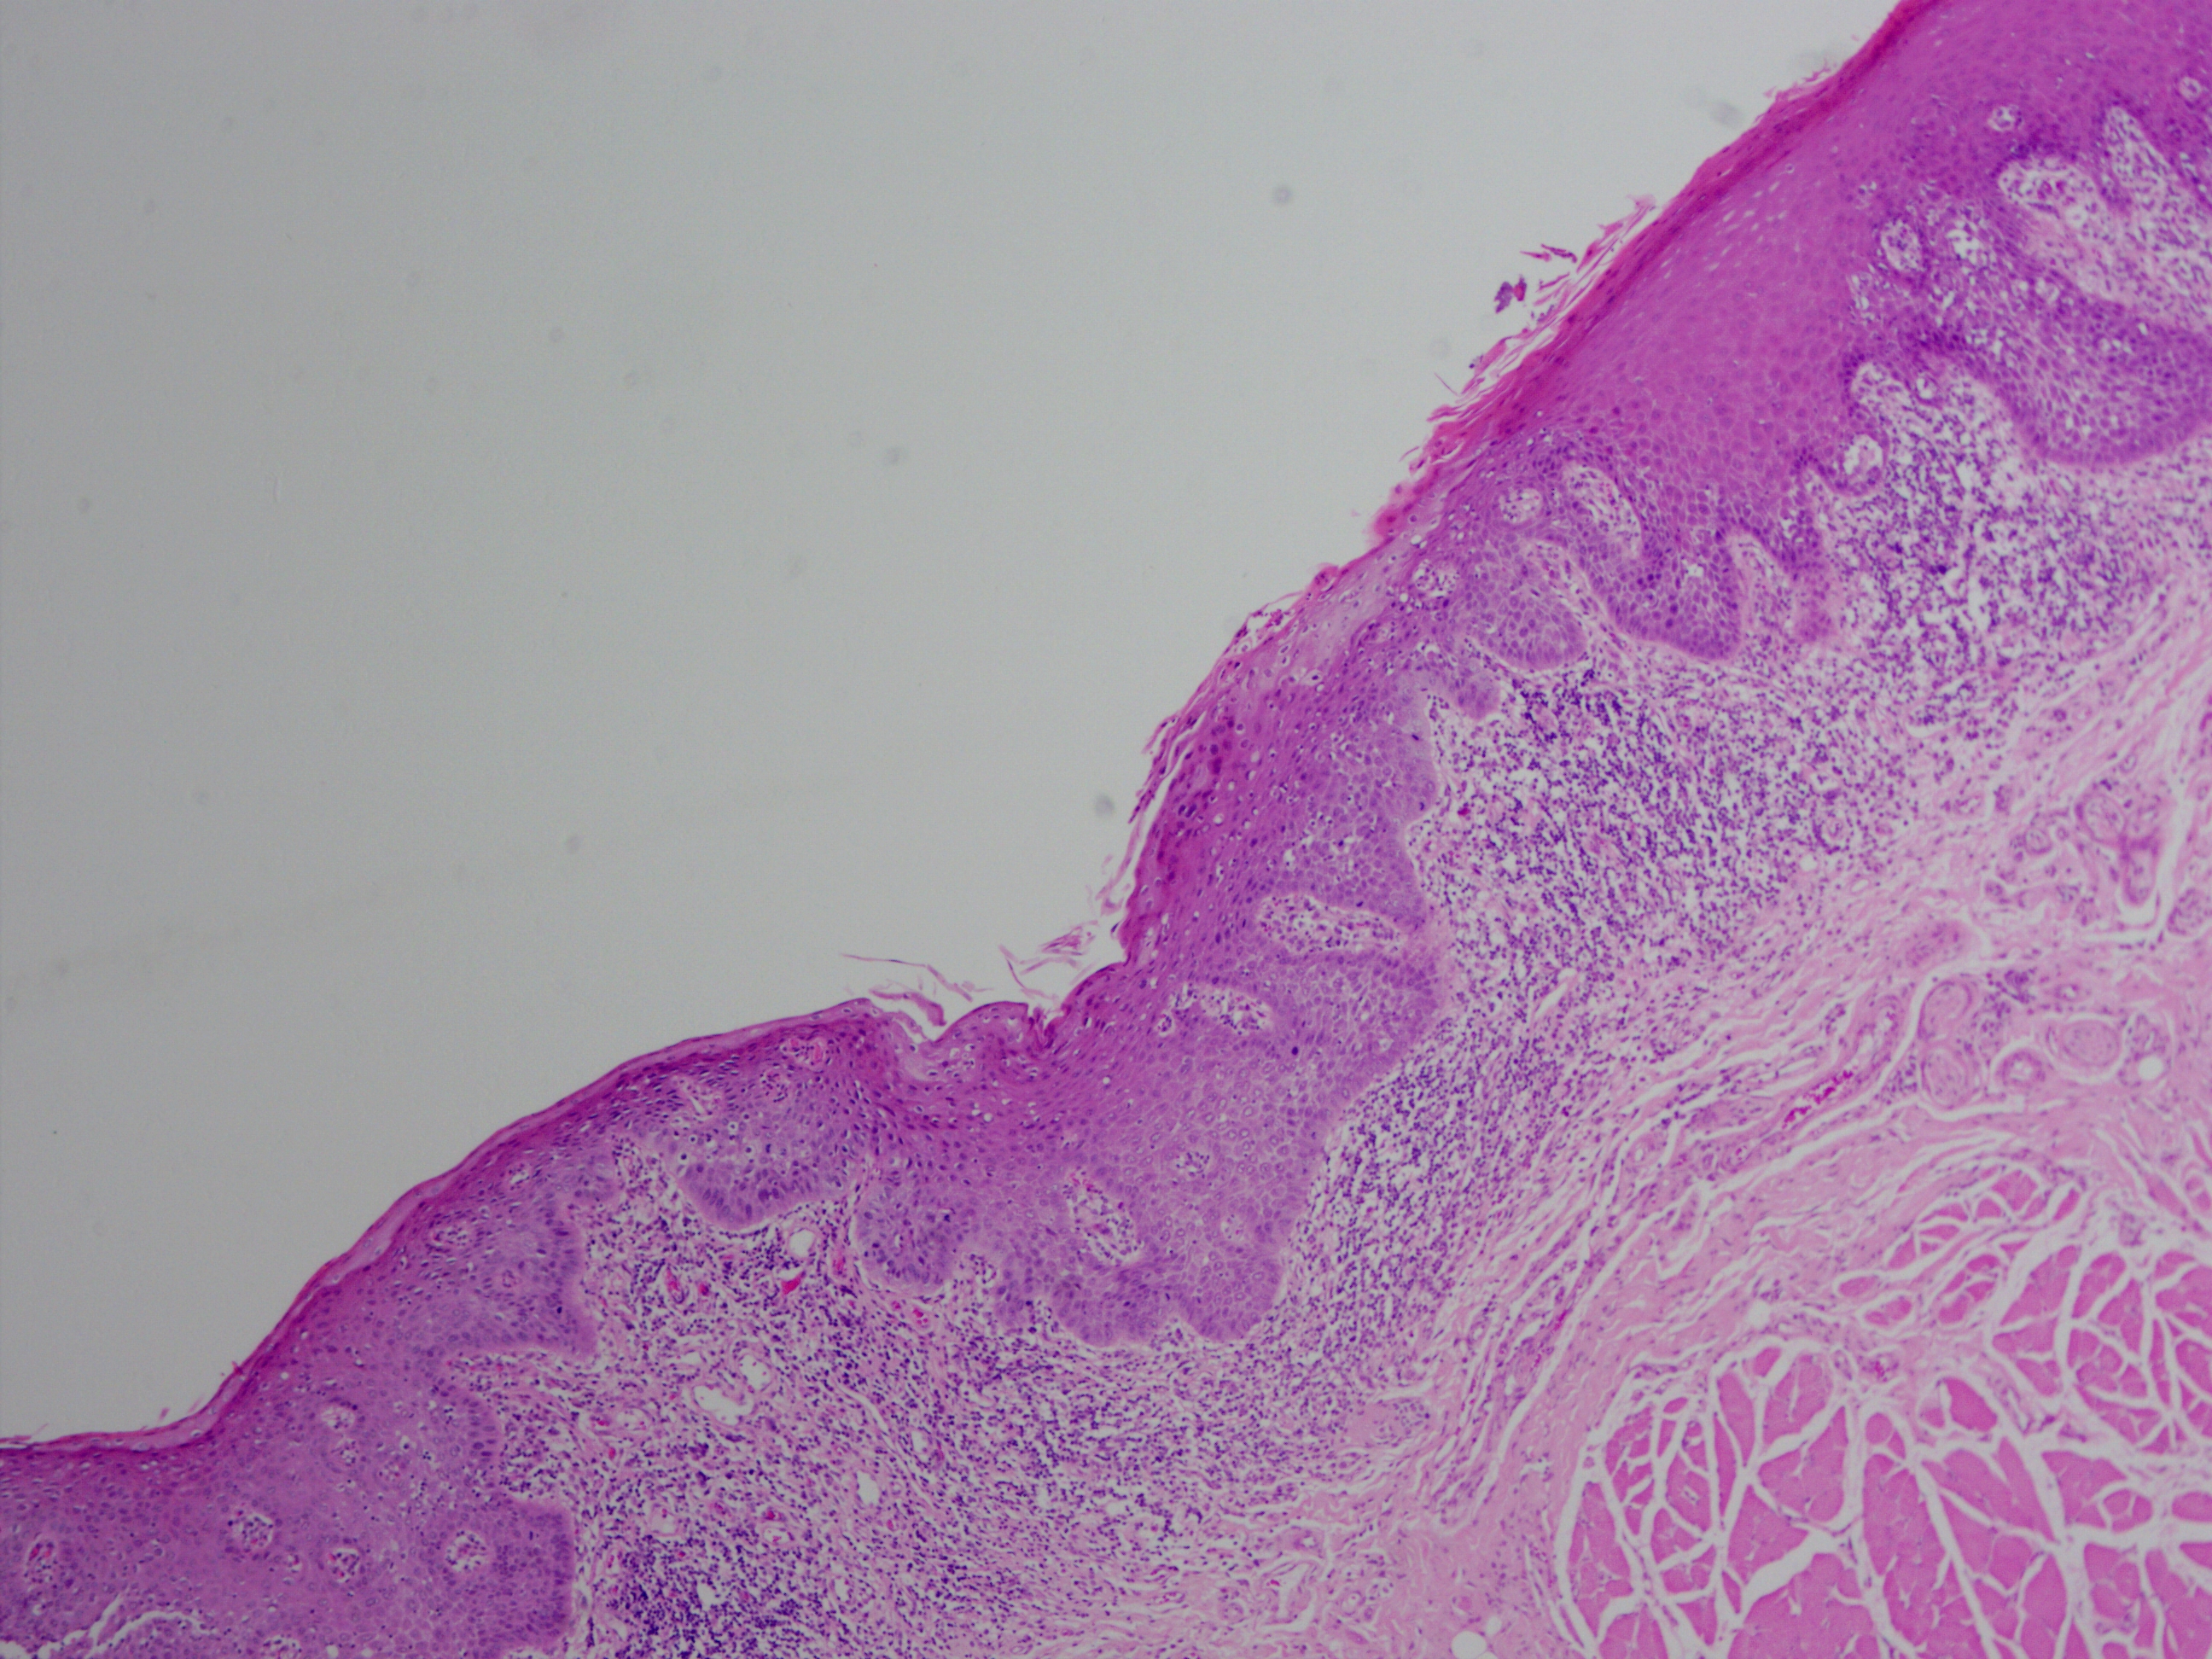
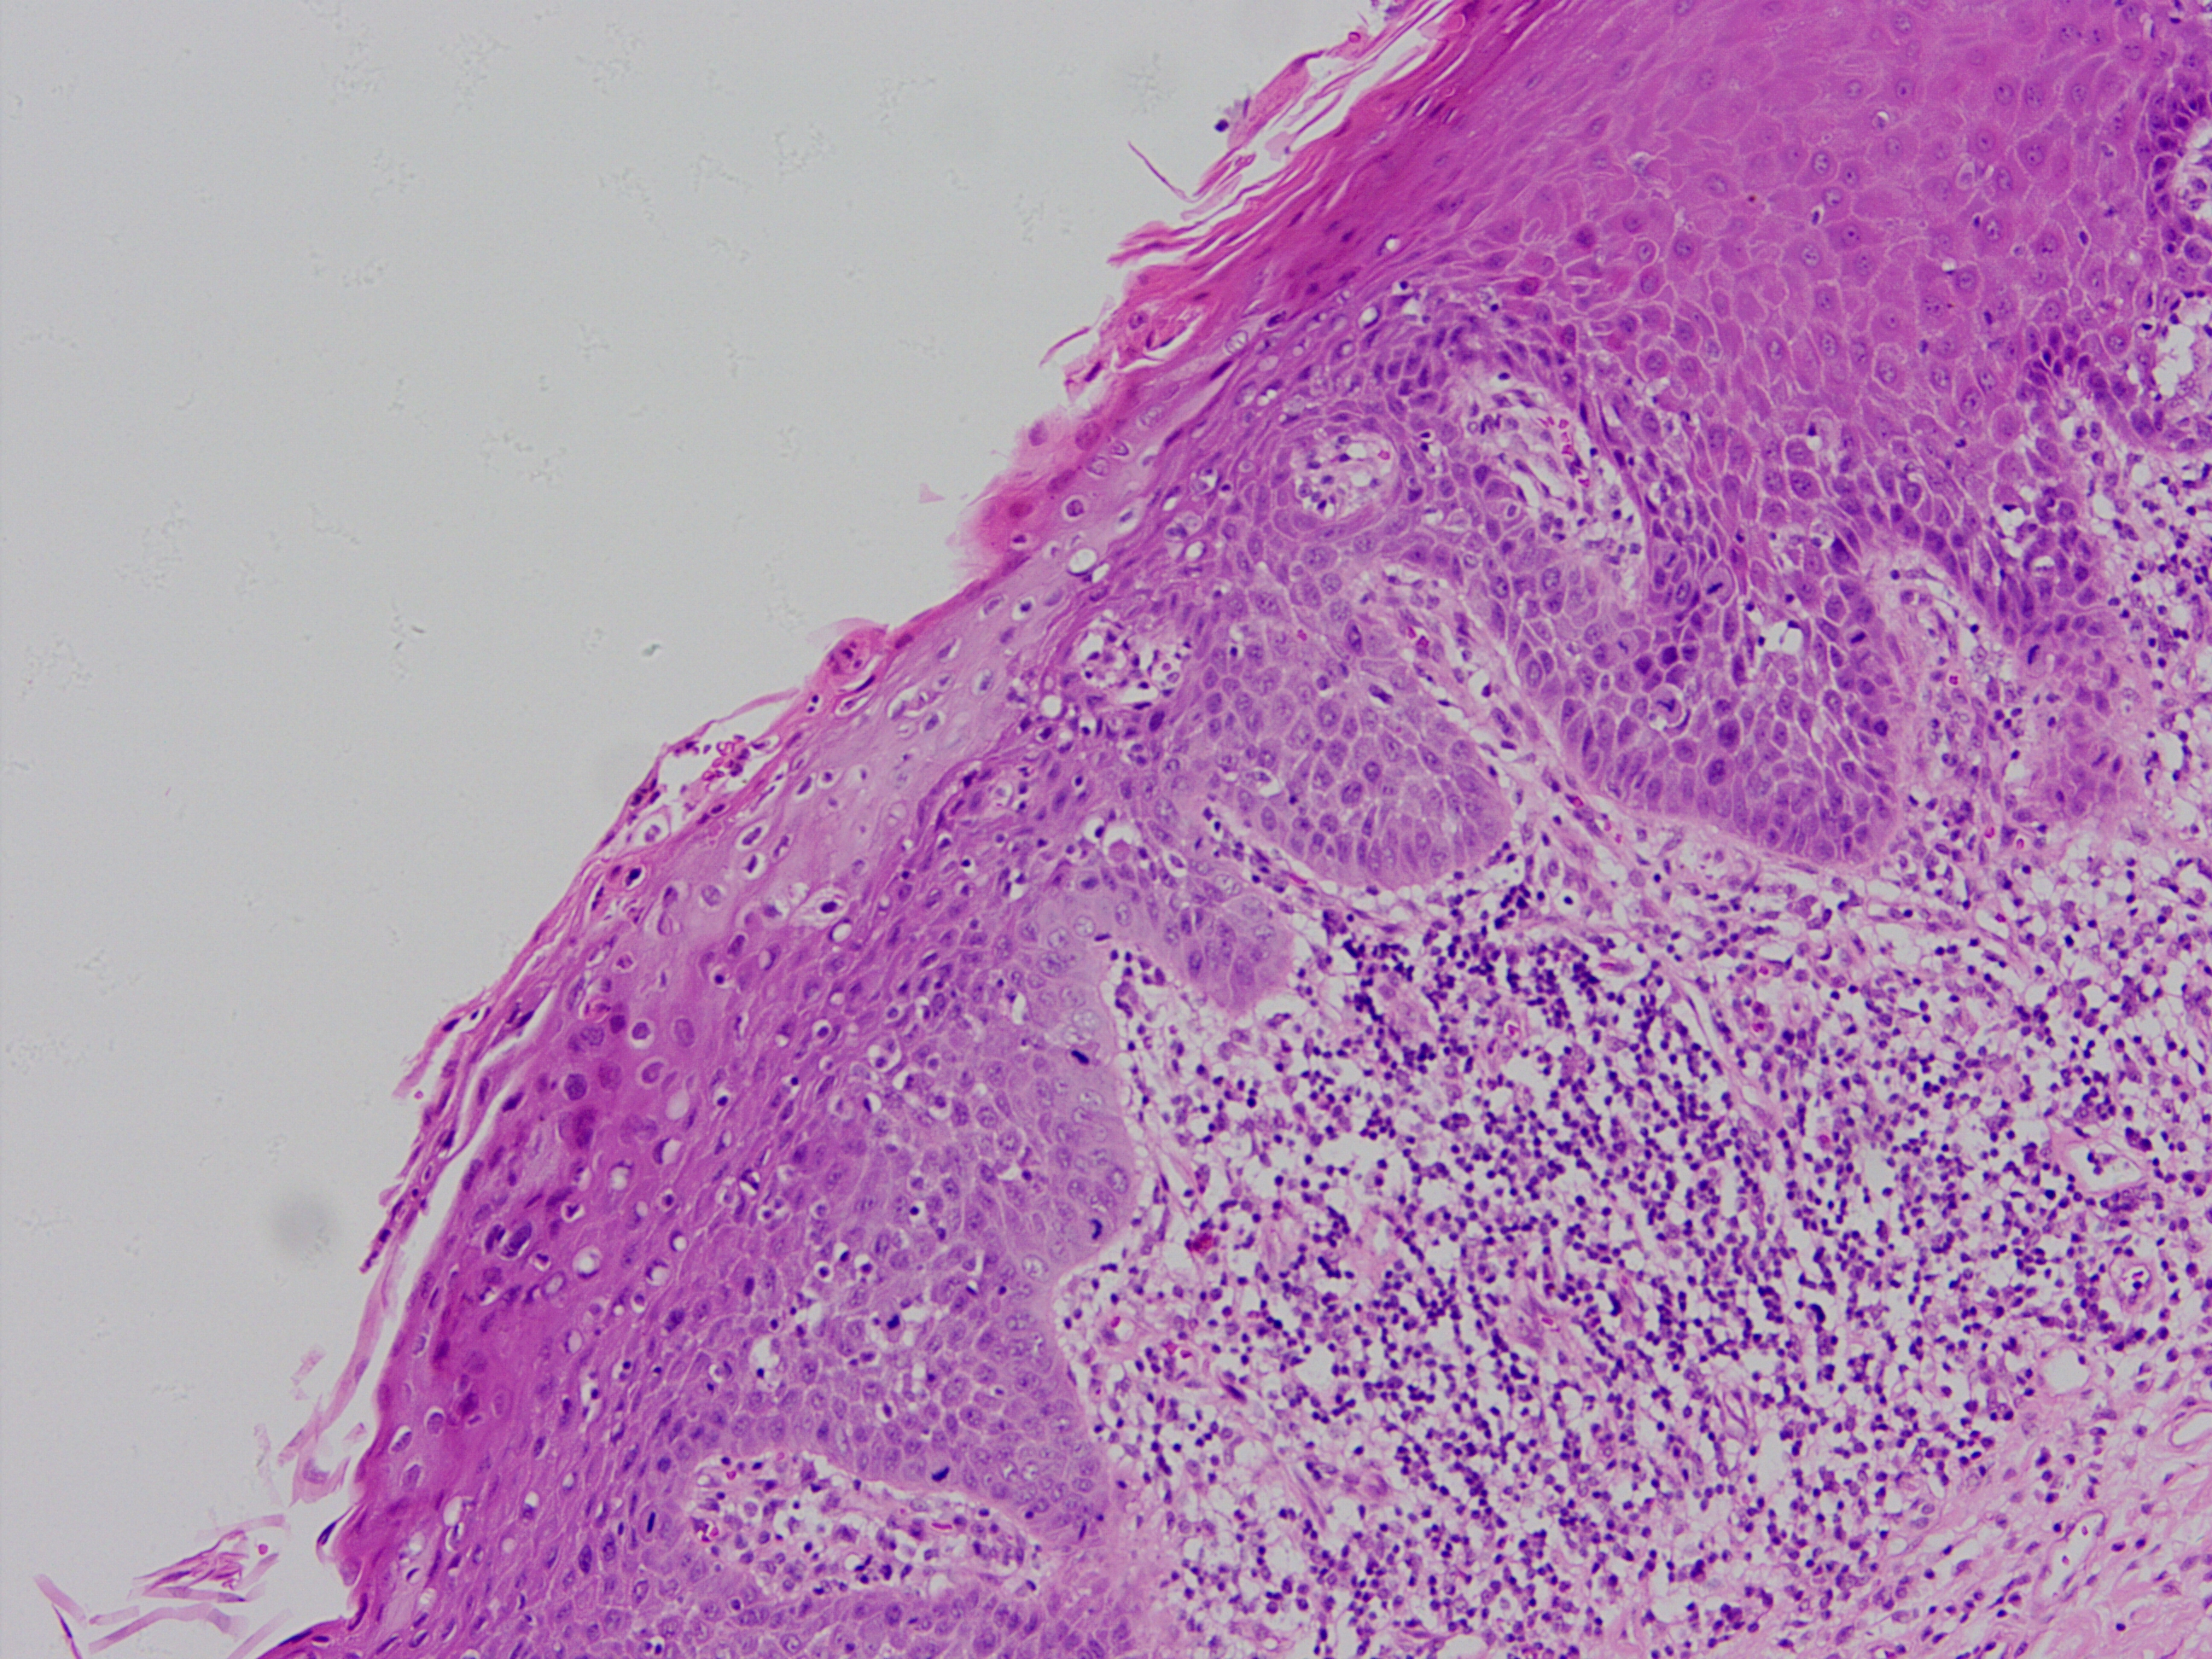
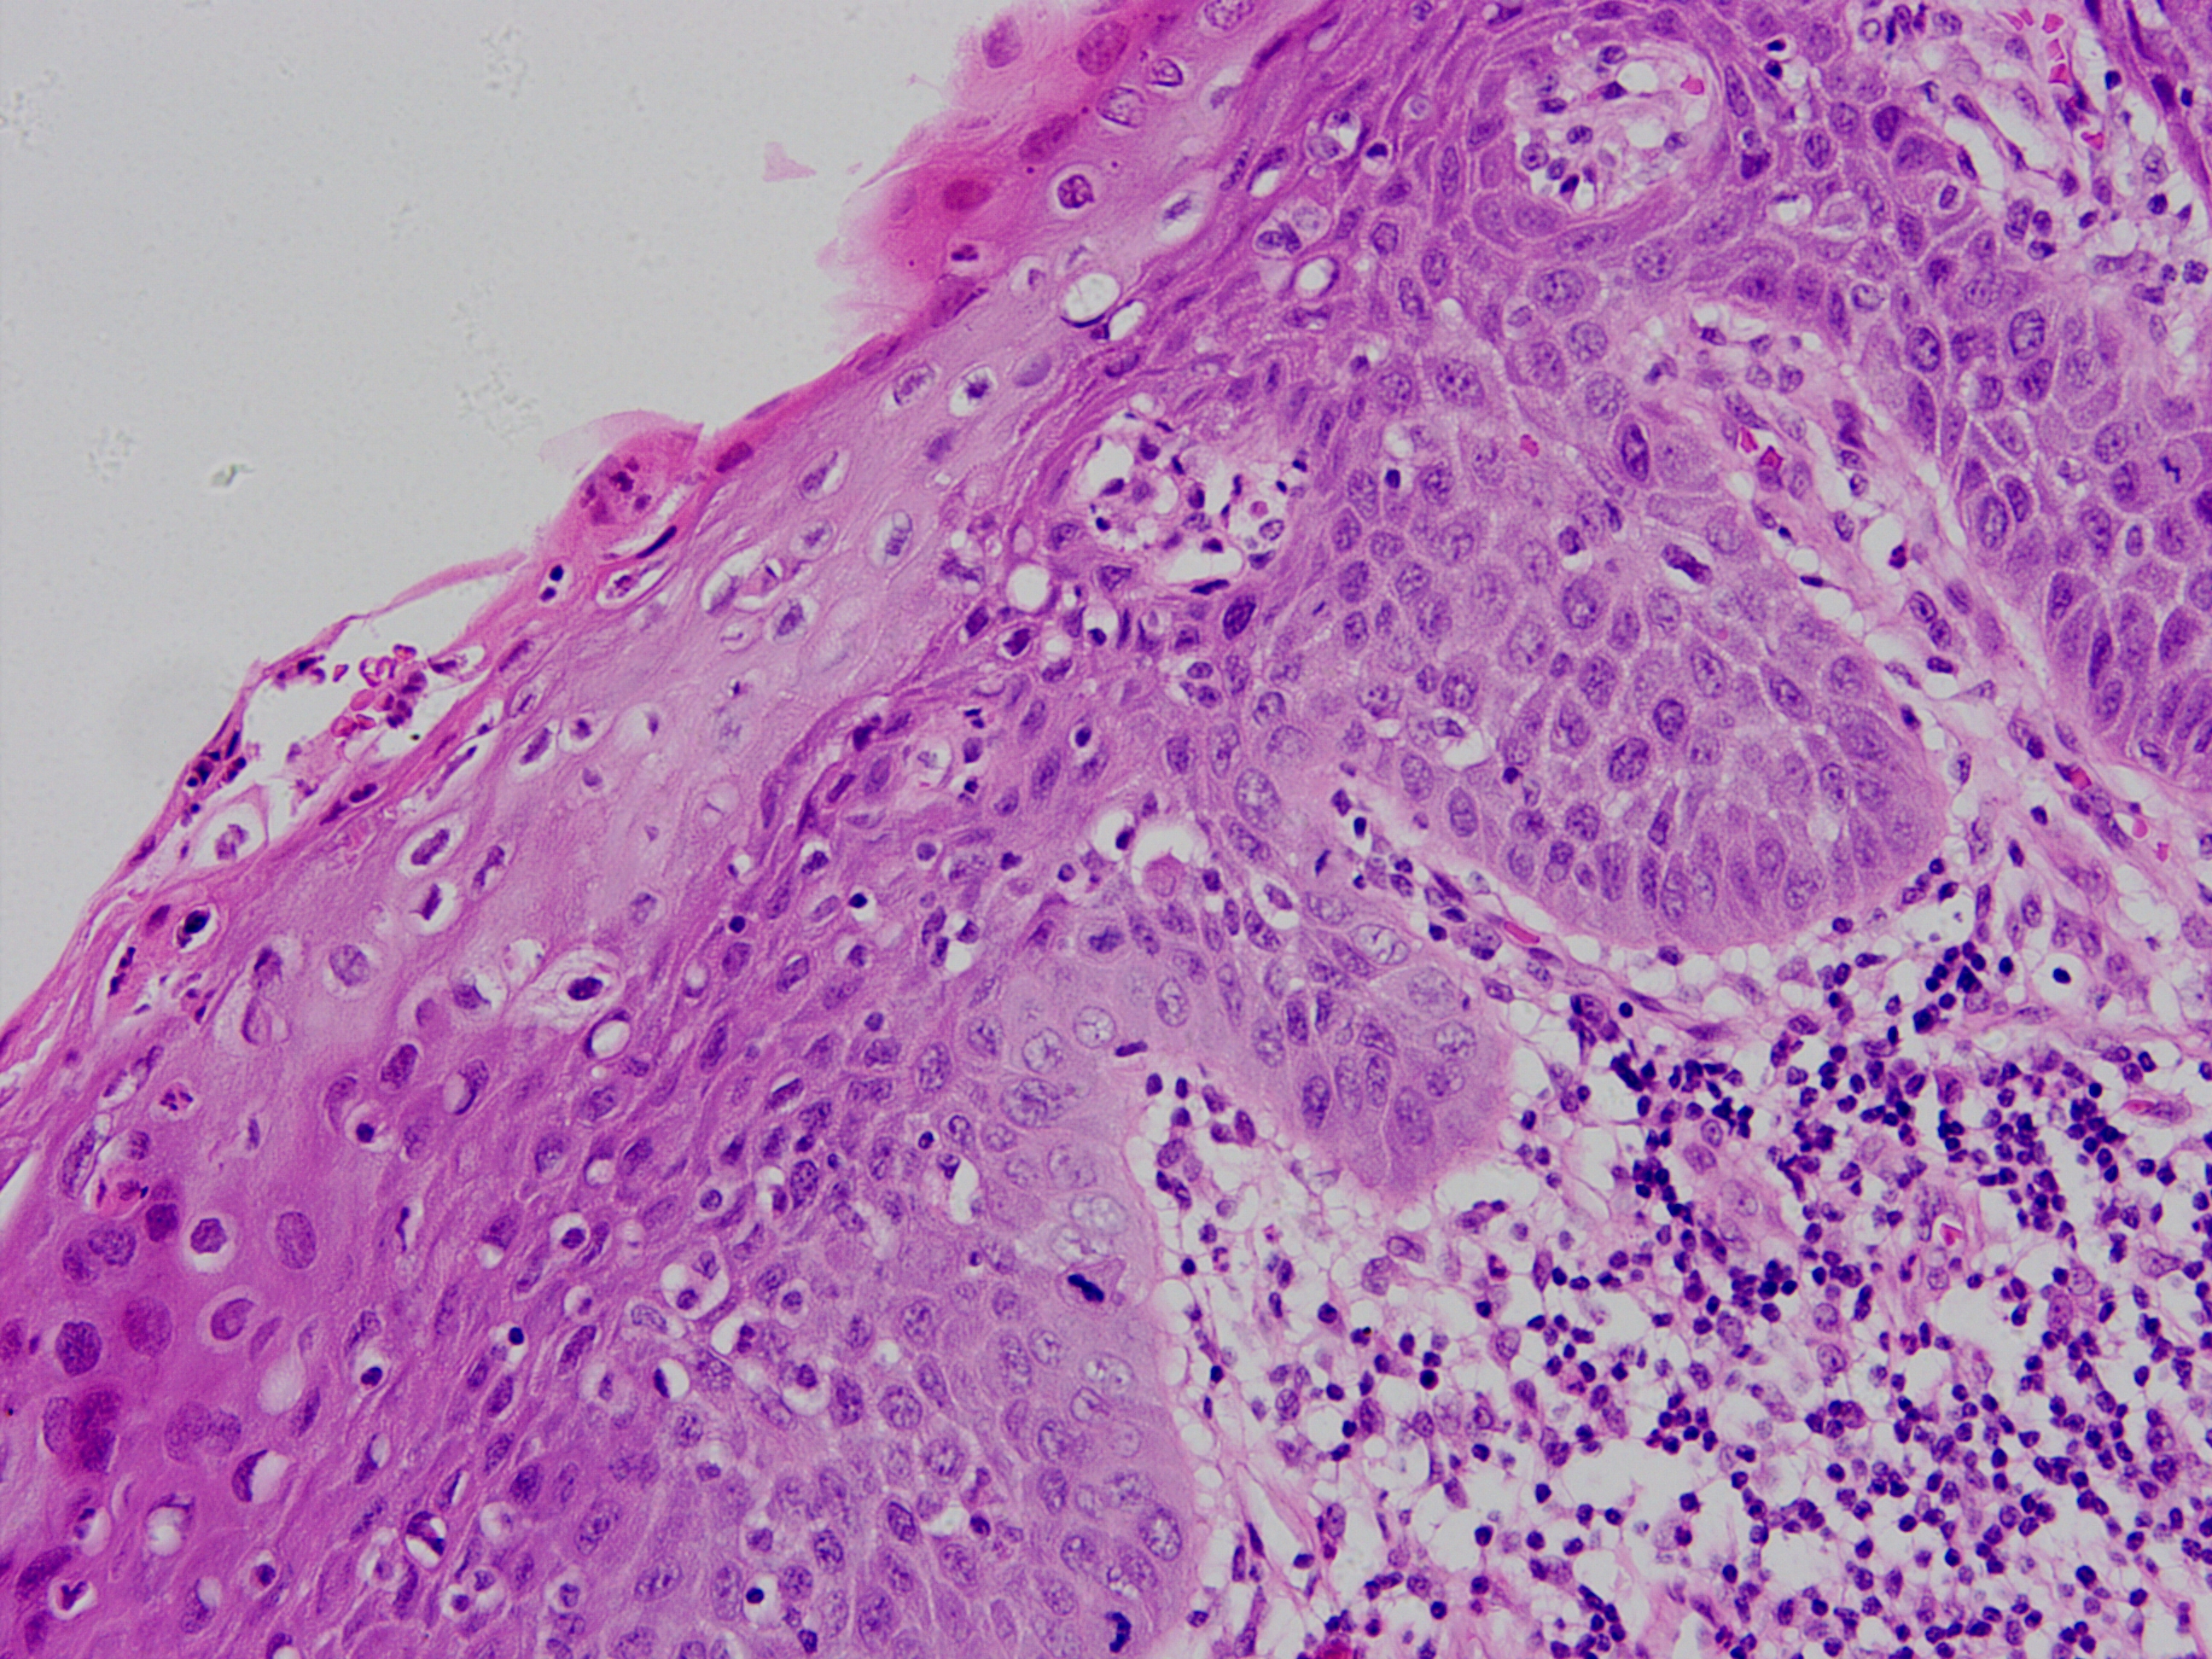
H&E section from the tongue showing the lesion at total magnifications of 40×, 100× and 200×, in that order.
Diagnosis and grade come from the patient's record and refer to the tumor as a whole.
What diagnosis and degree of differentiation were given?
Well differentiated squamous cell carcinoma (G1).